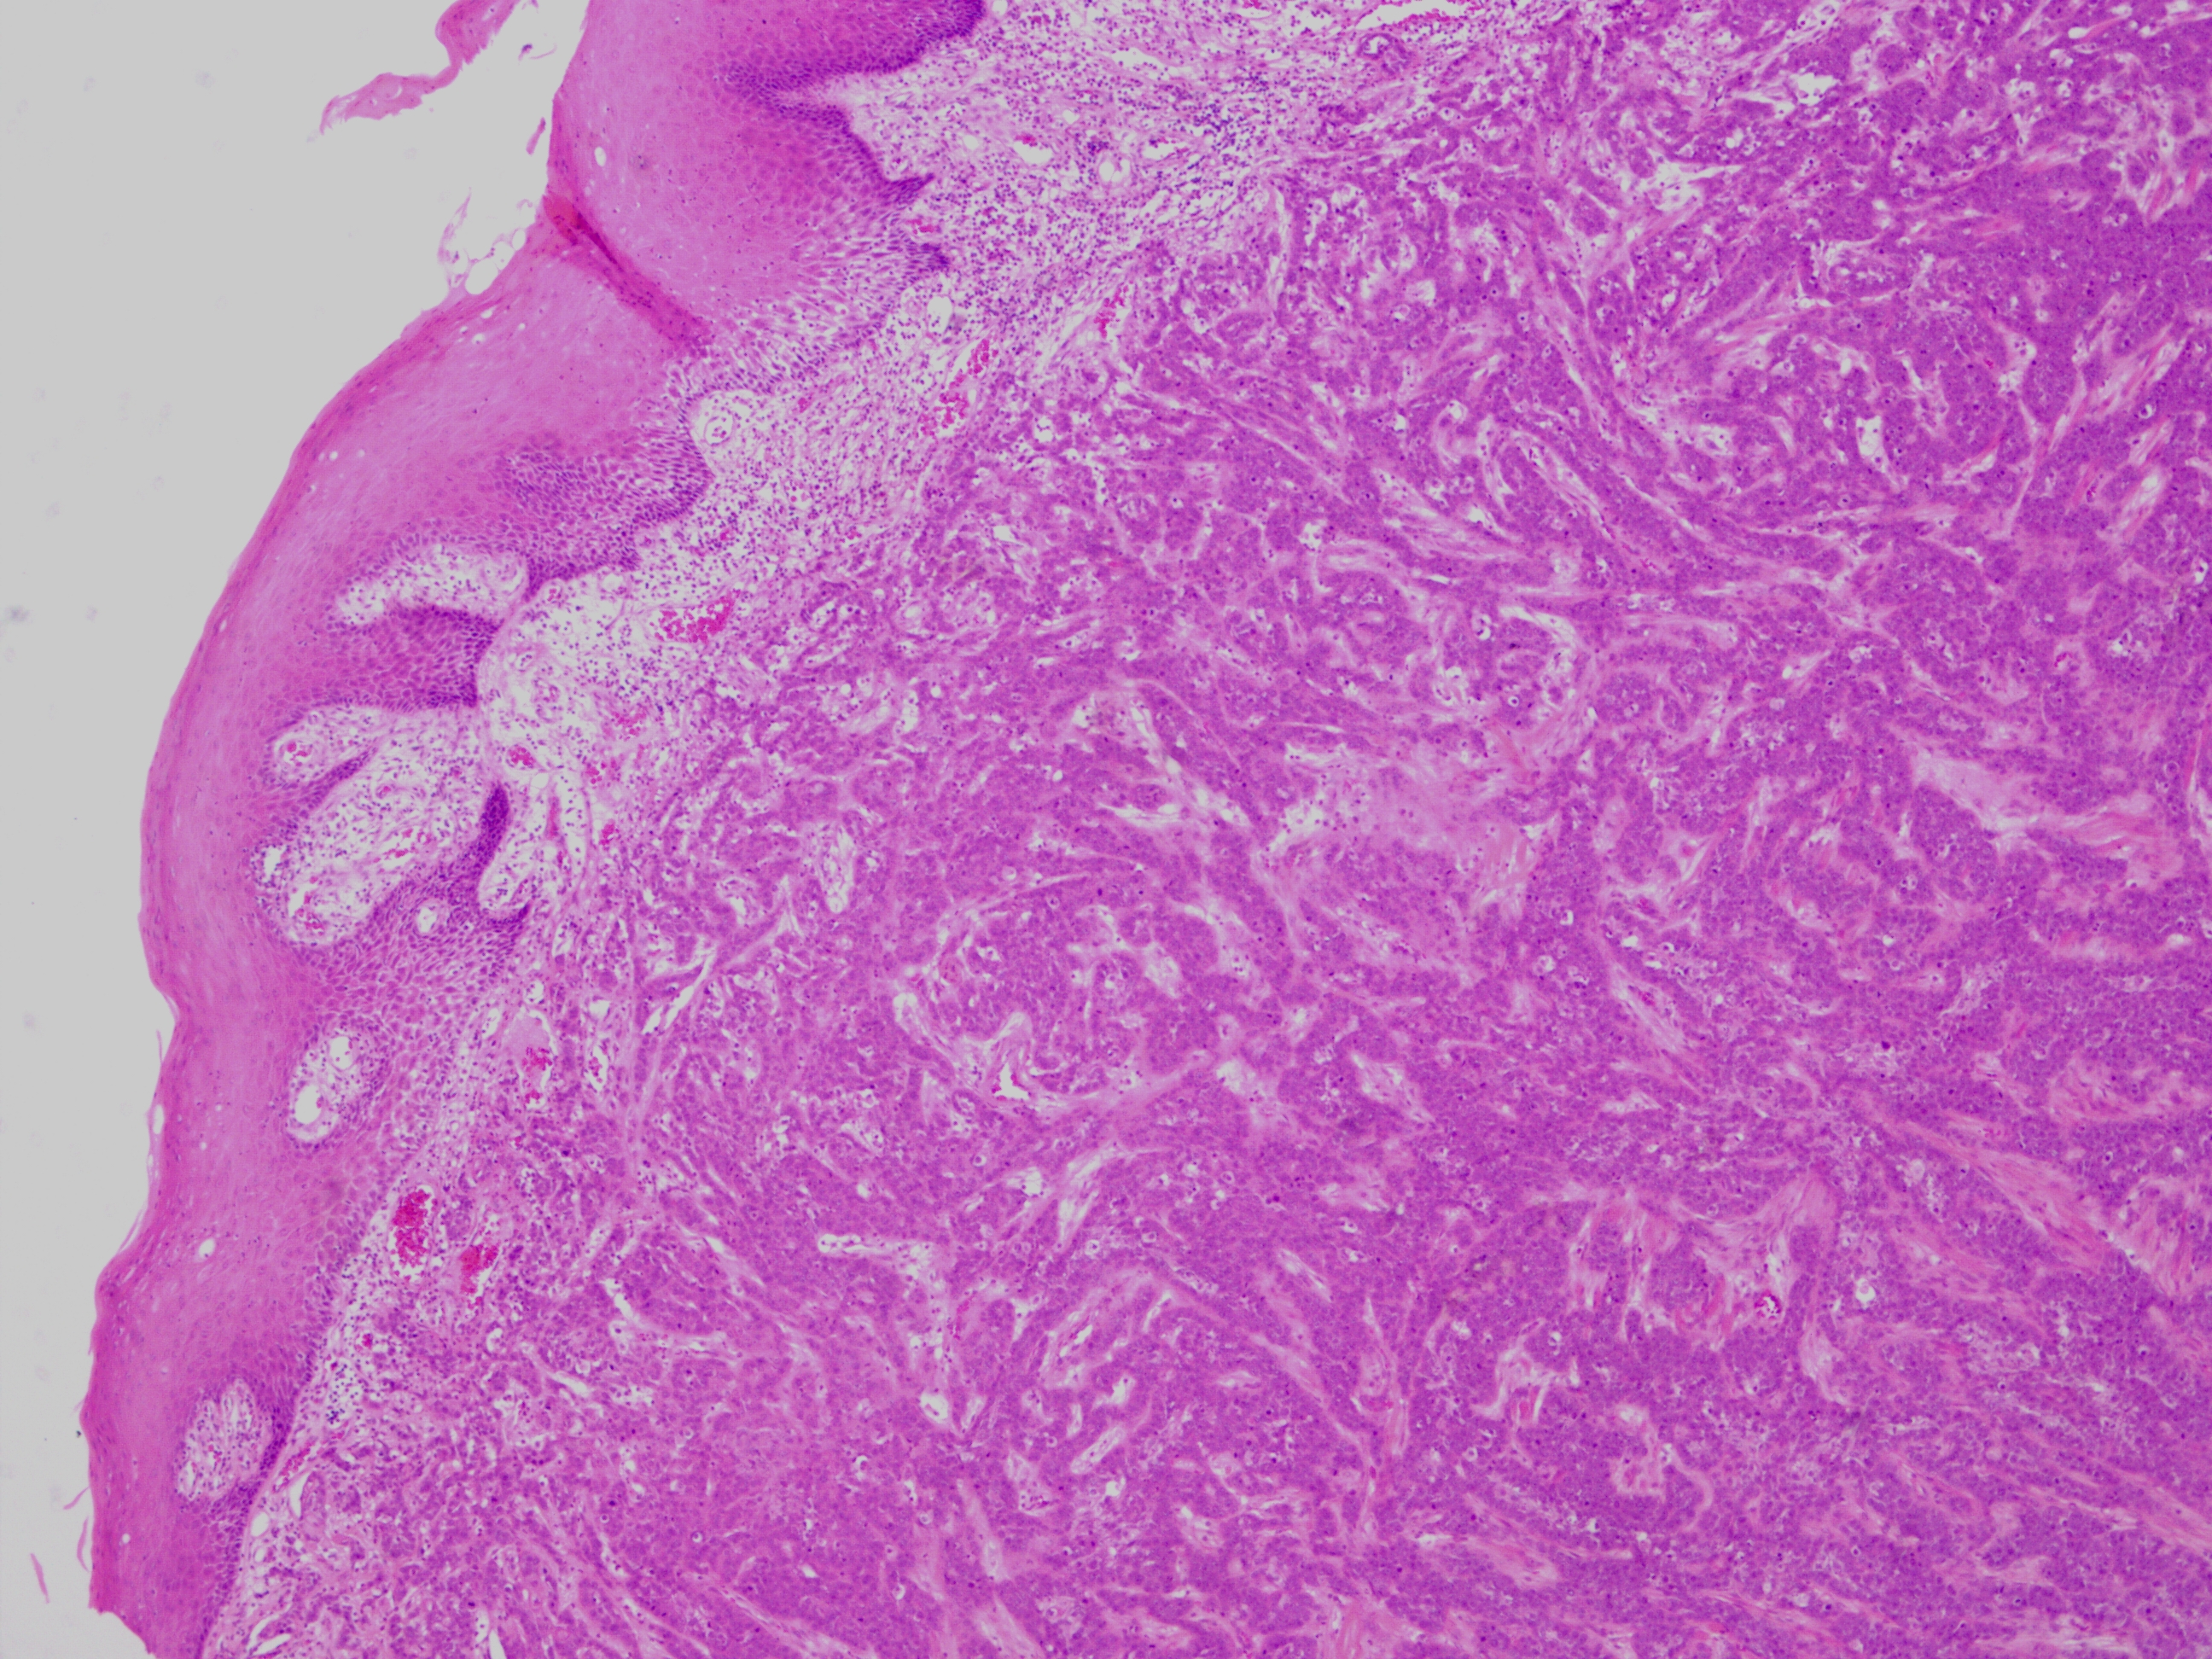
View 1: ×40.
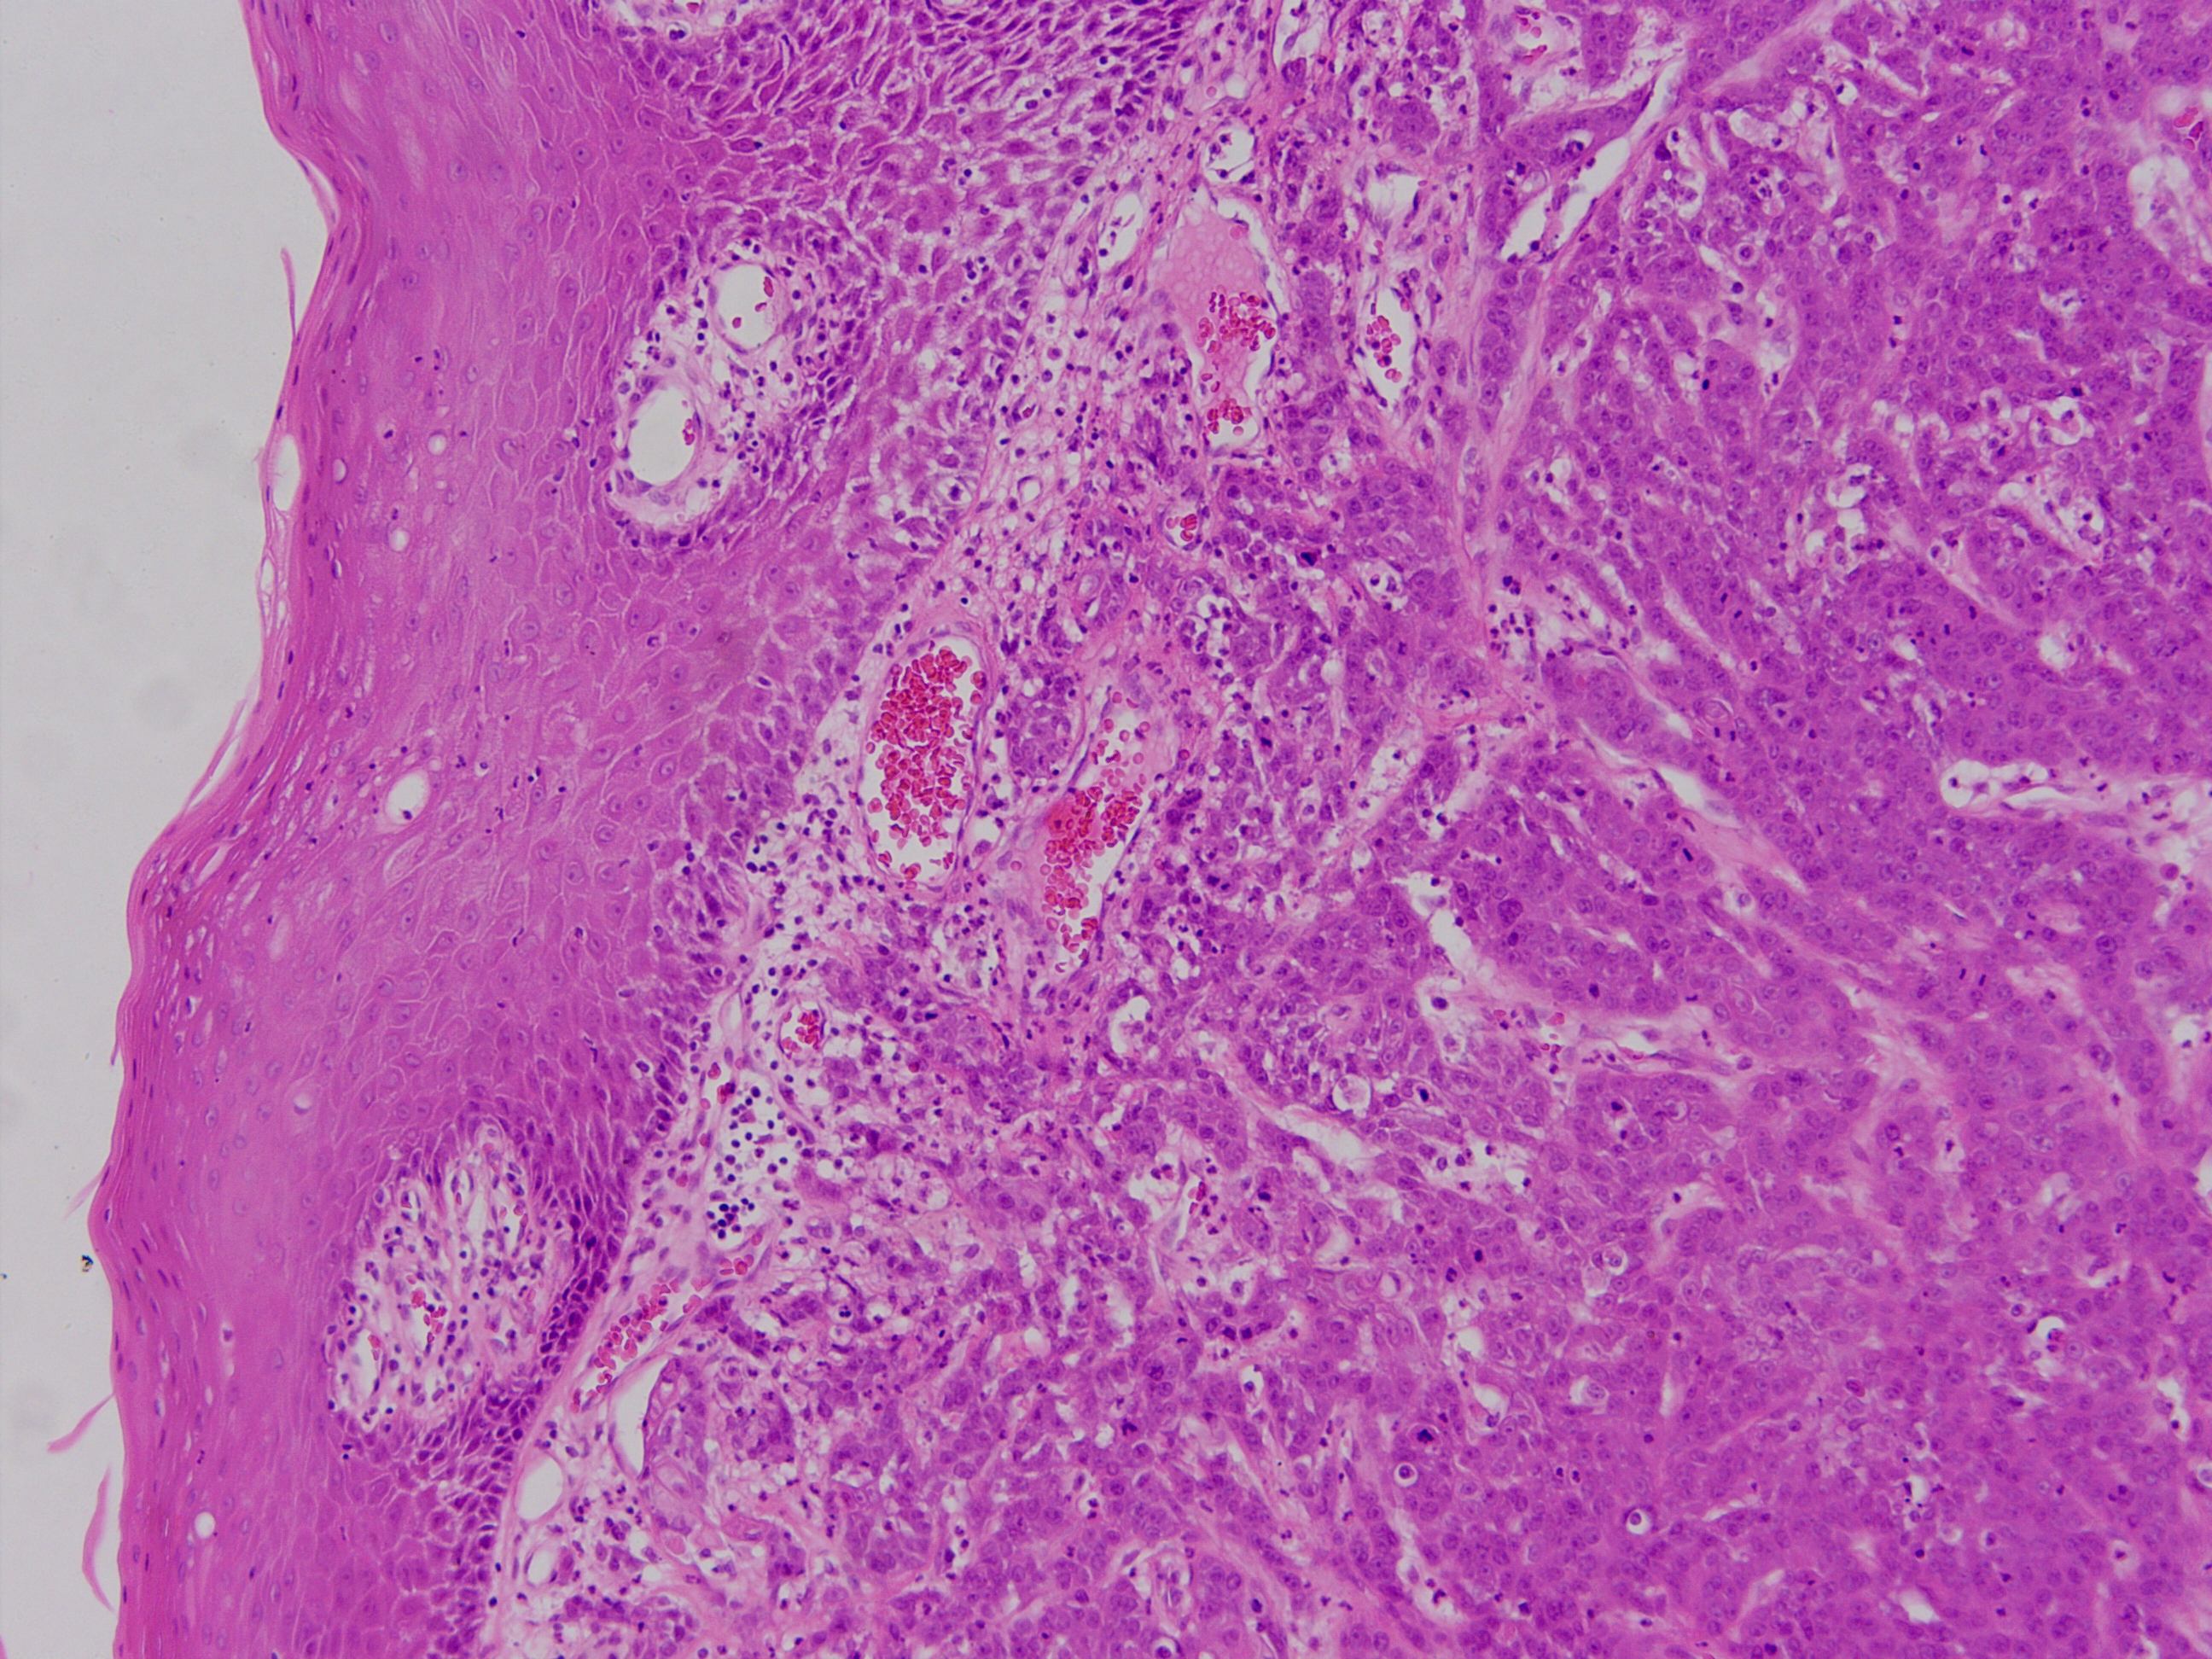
View 2: ×100.
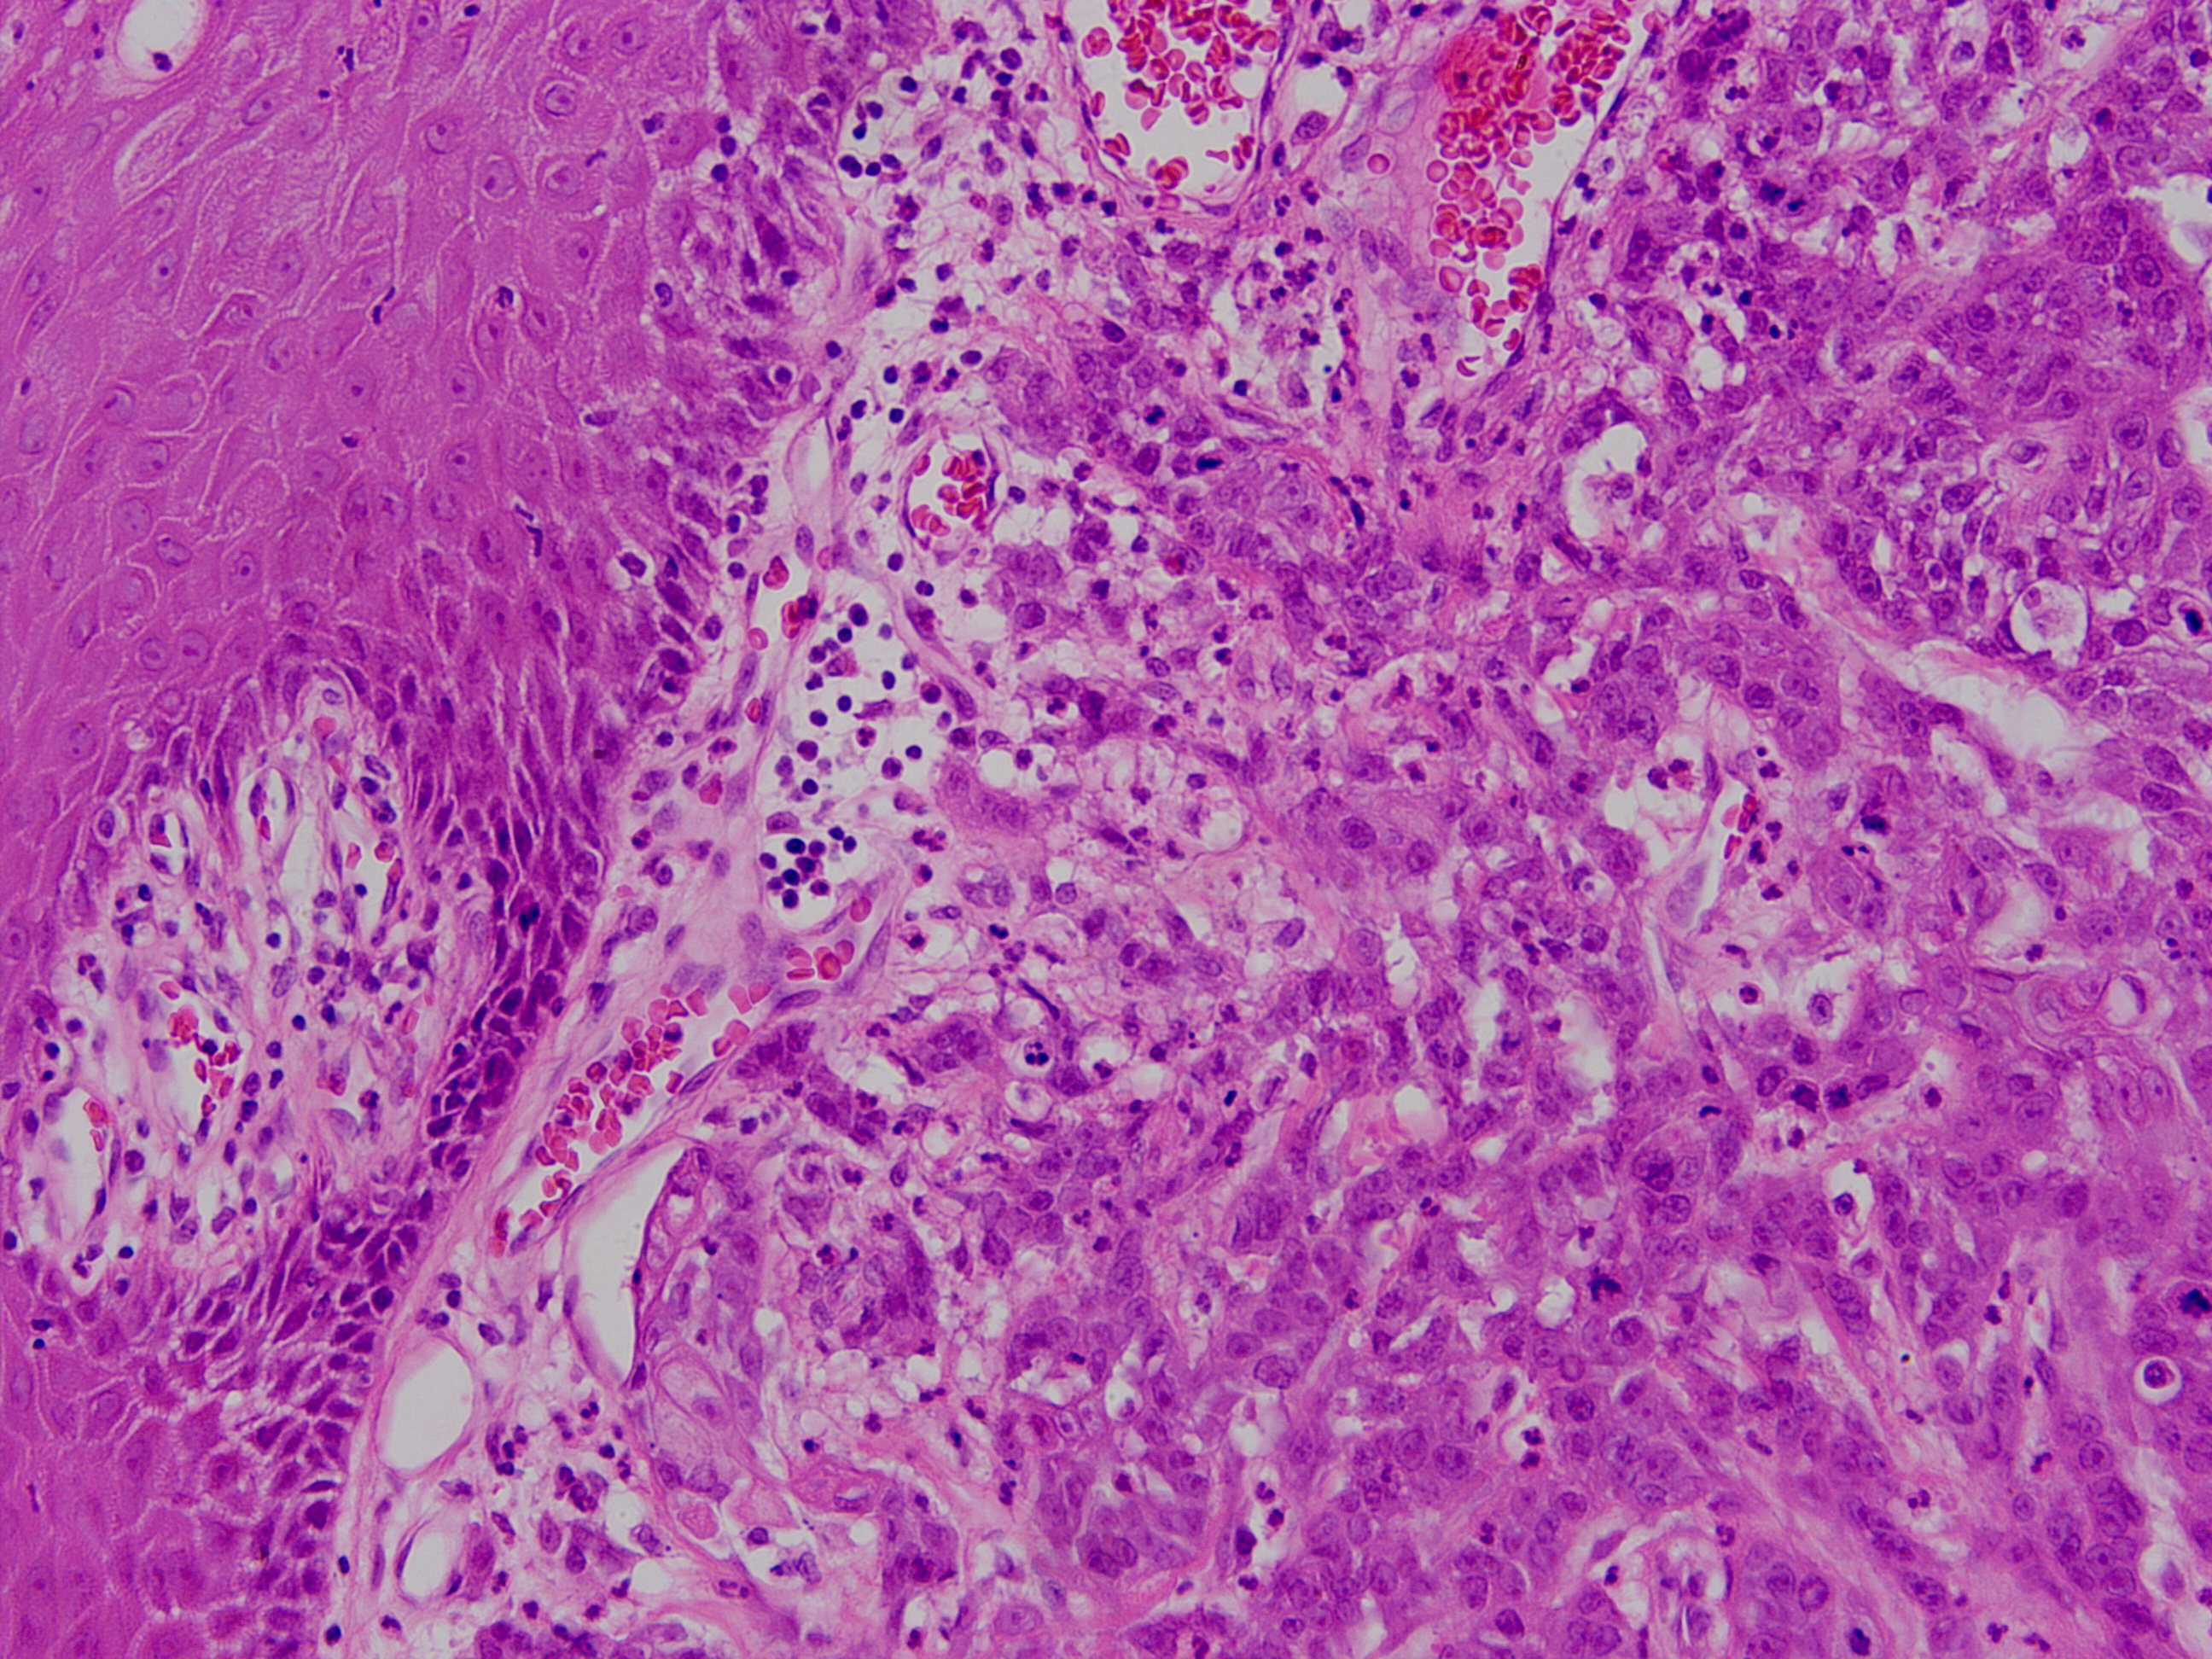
View 3: ×200.
Histology of a lesion of the tongue (H&E). The pathologist photographed the tumor.
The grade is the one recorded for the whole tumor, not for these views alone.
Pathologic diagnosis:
Moderately differentiated squamous cell carcinoma (G2).